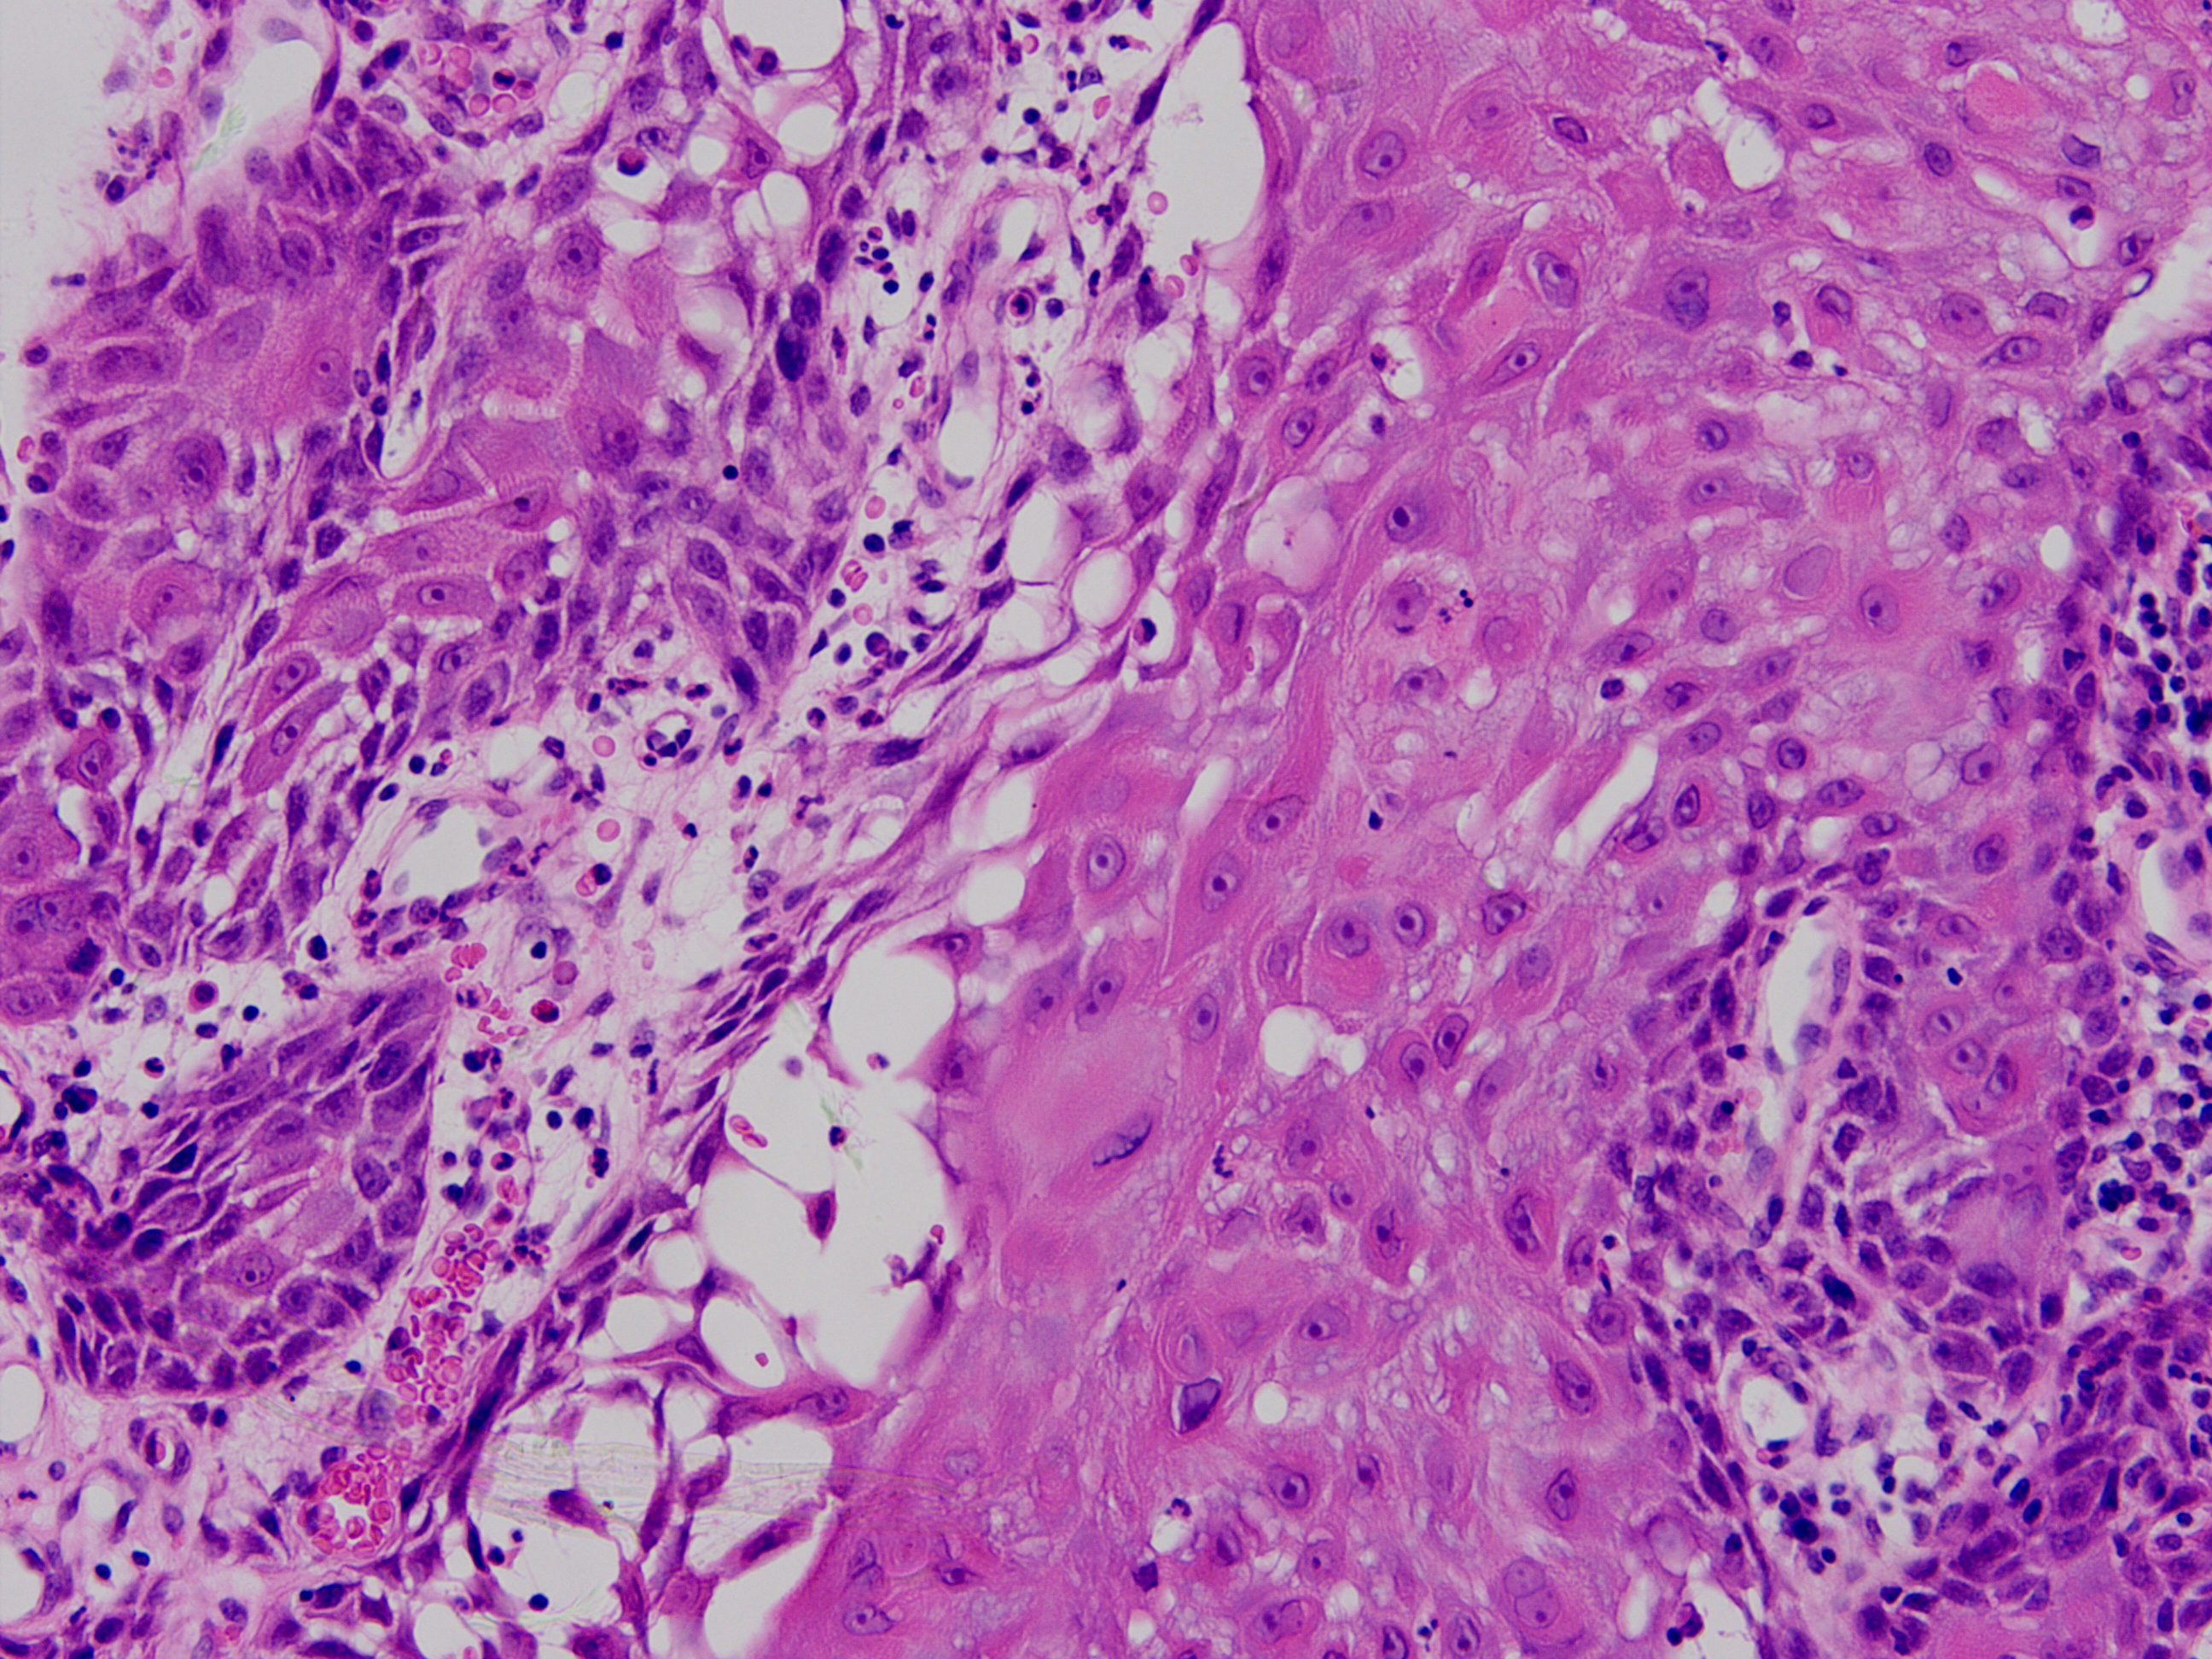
Image 1: H&E stain, 20x objective.
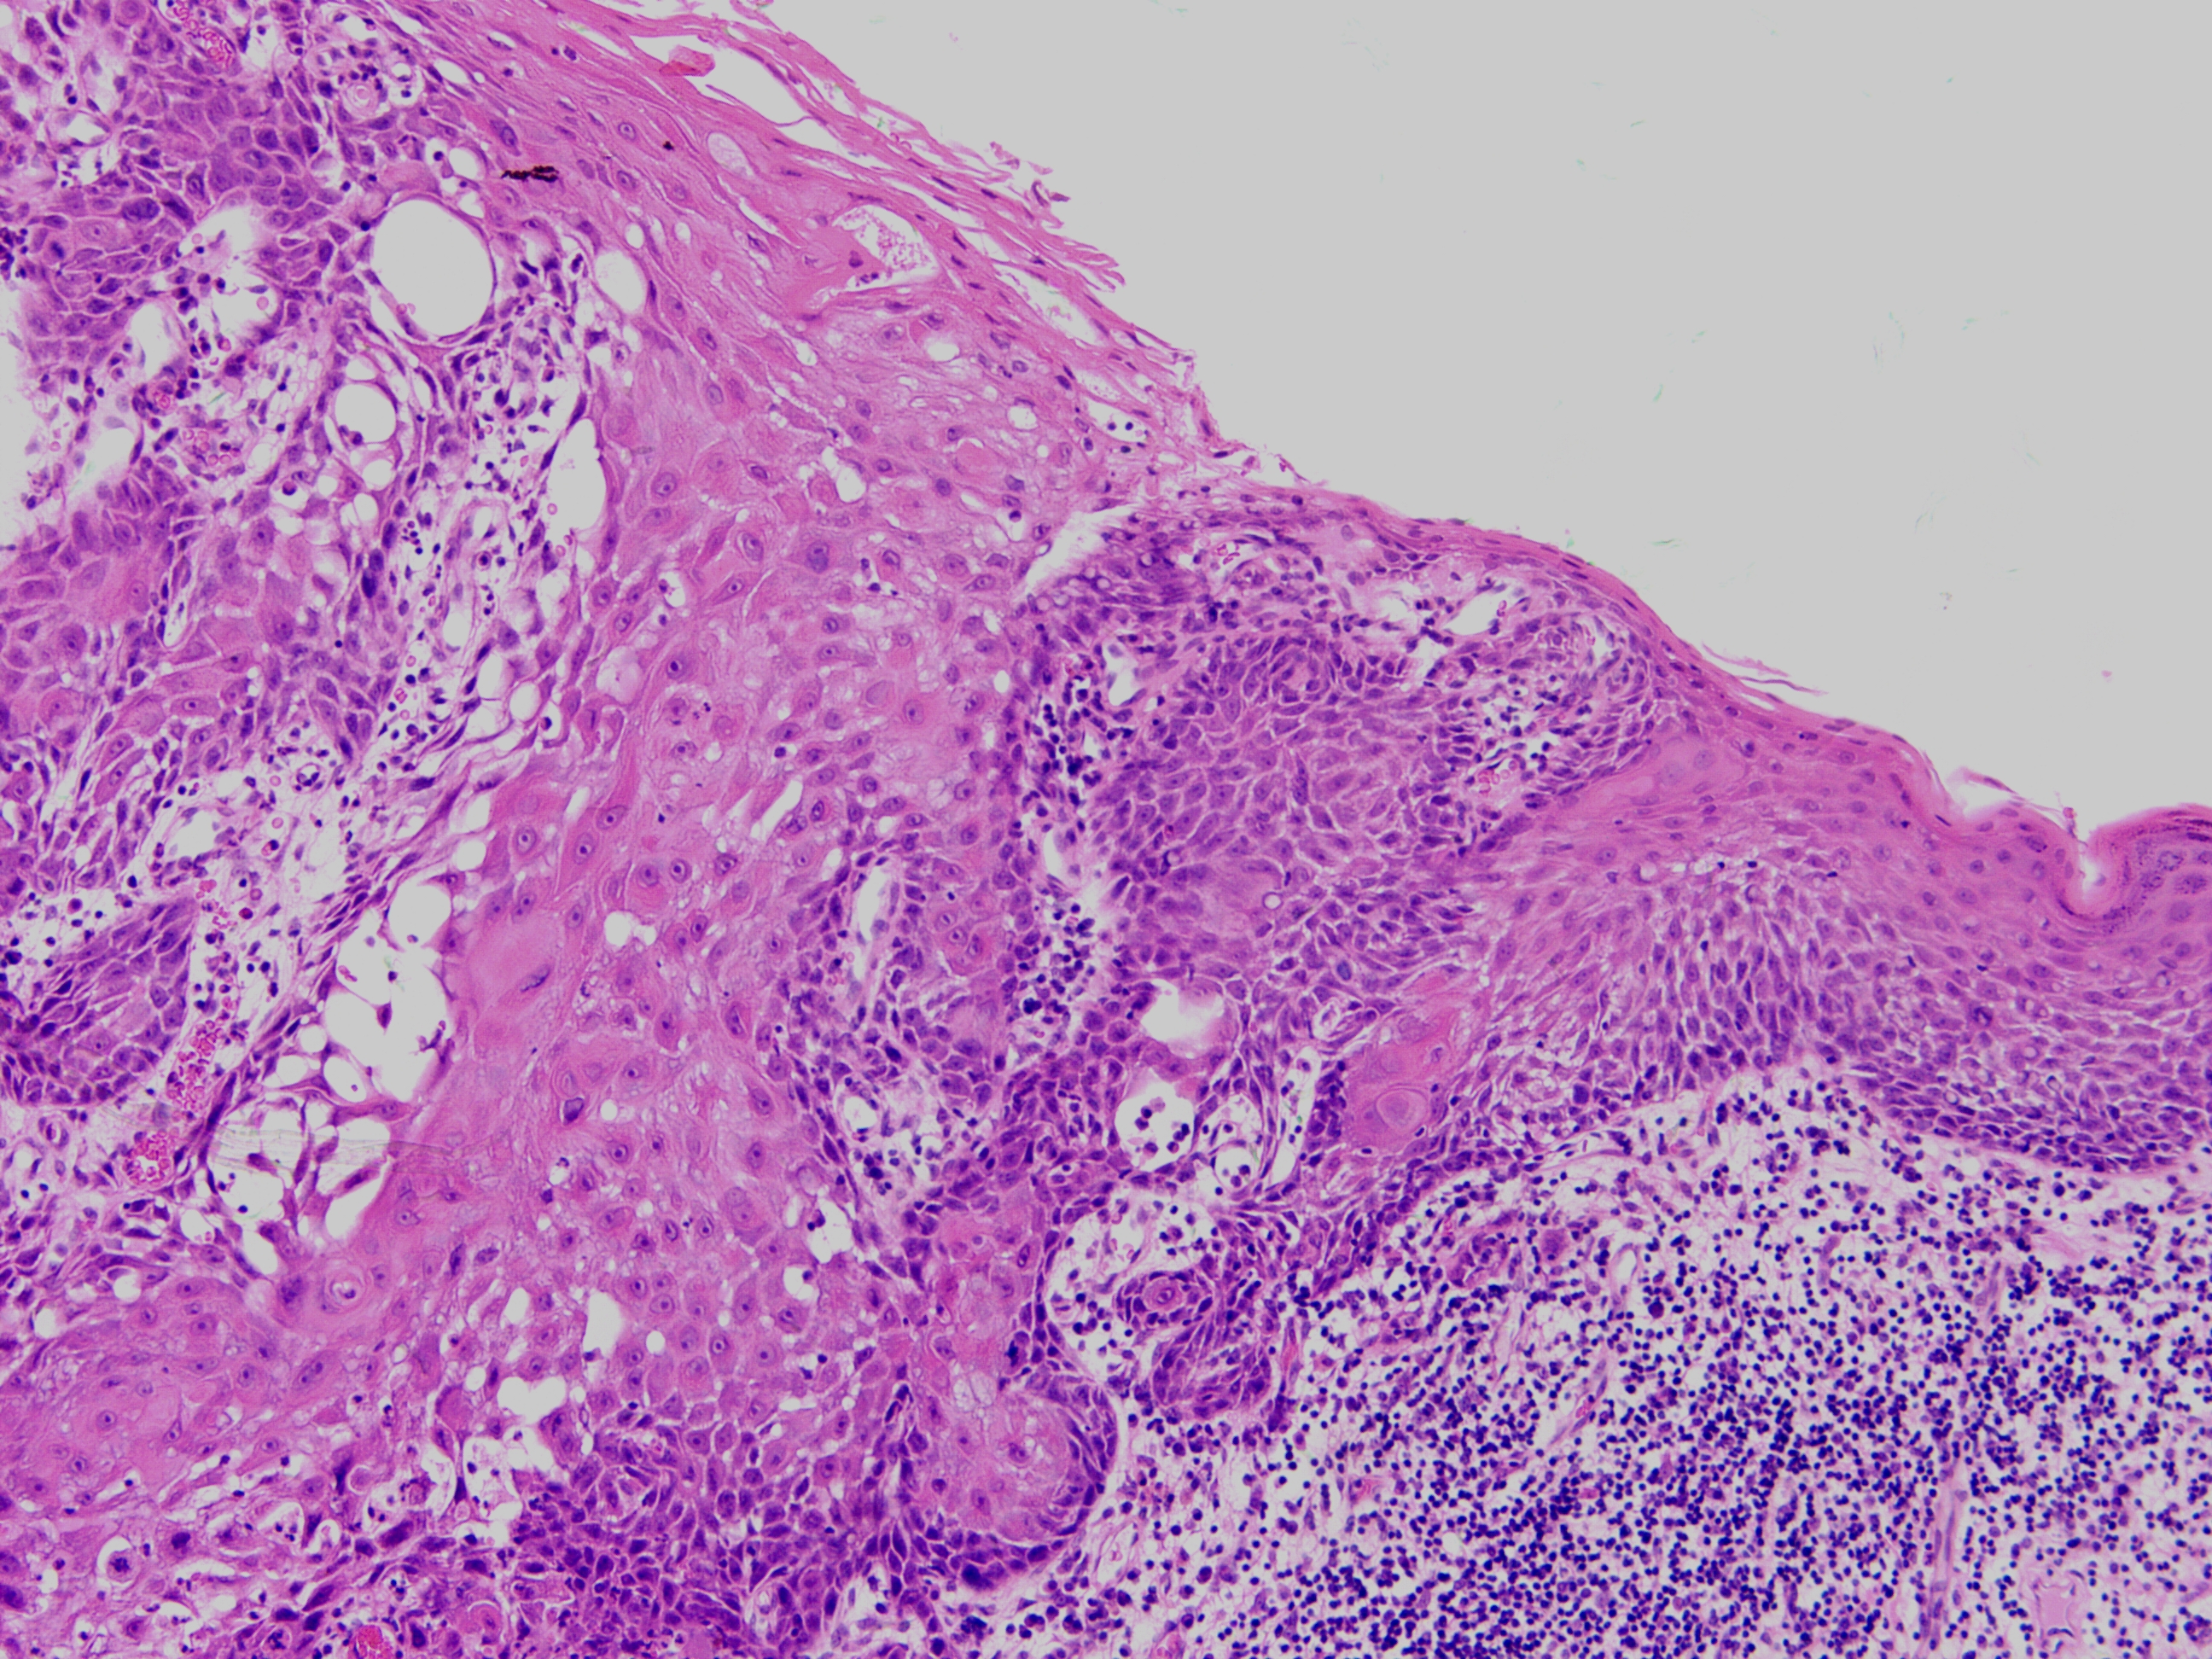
Image 2: H&E stain, 10x objective.
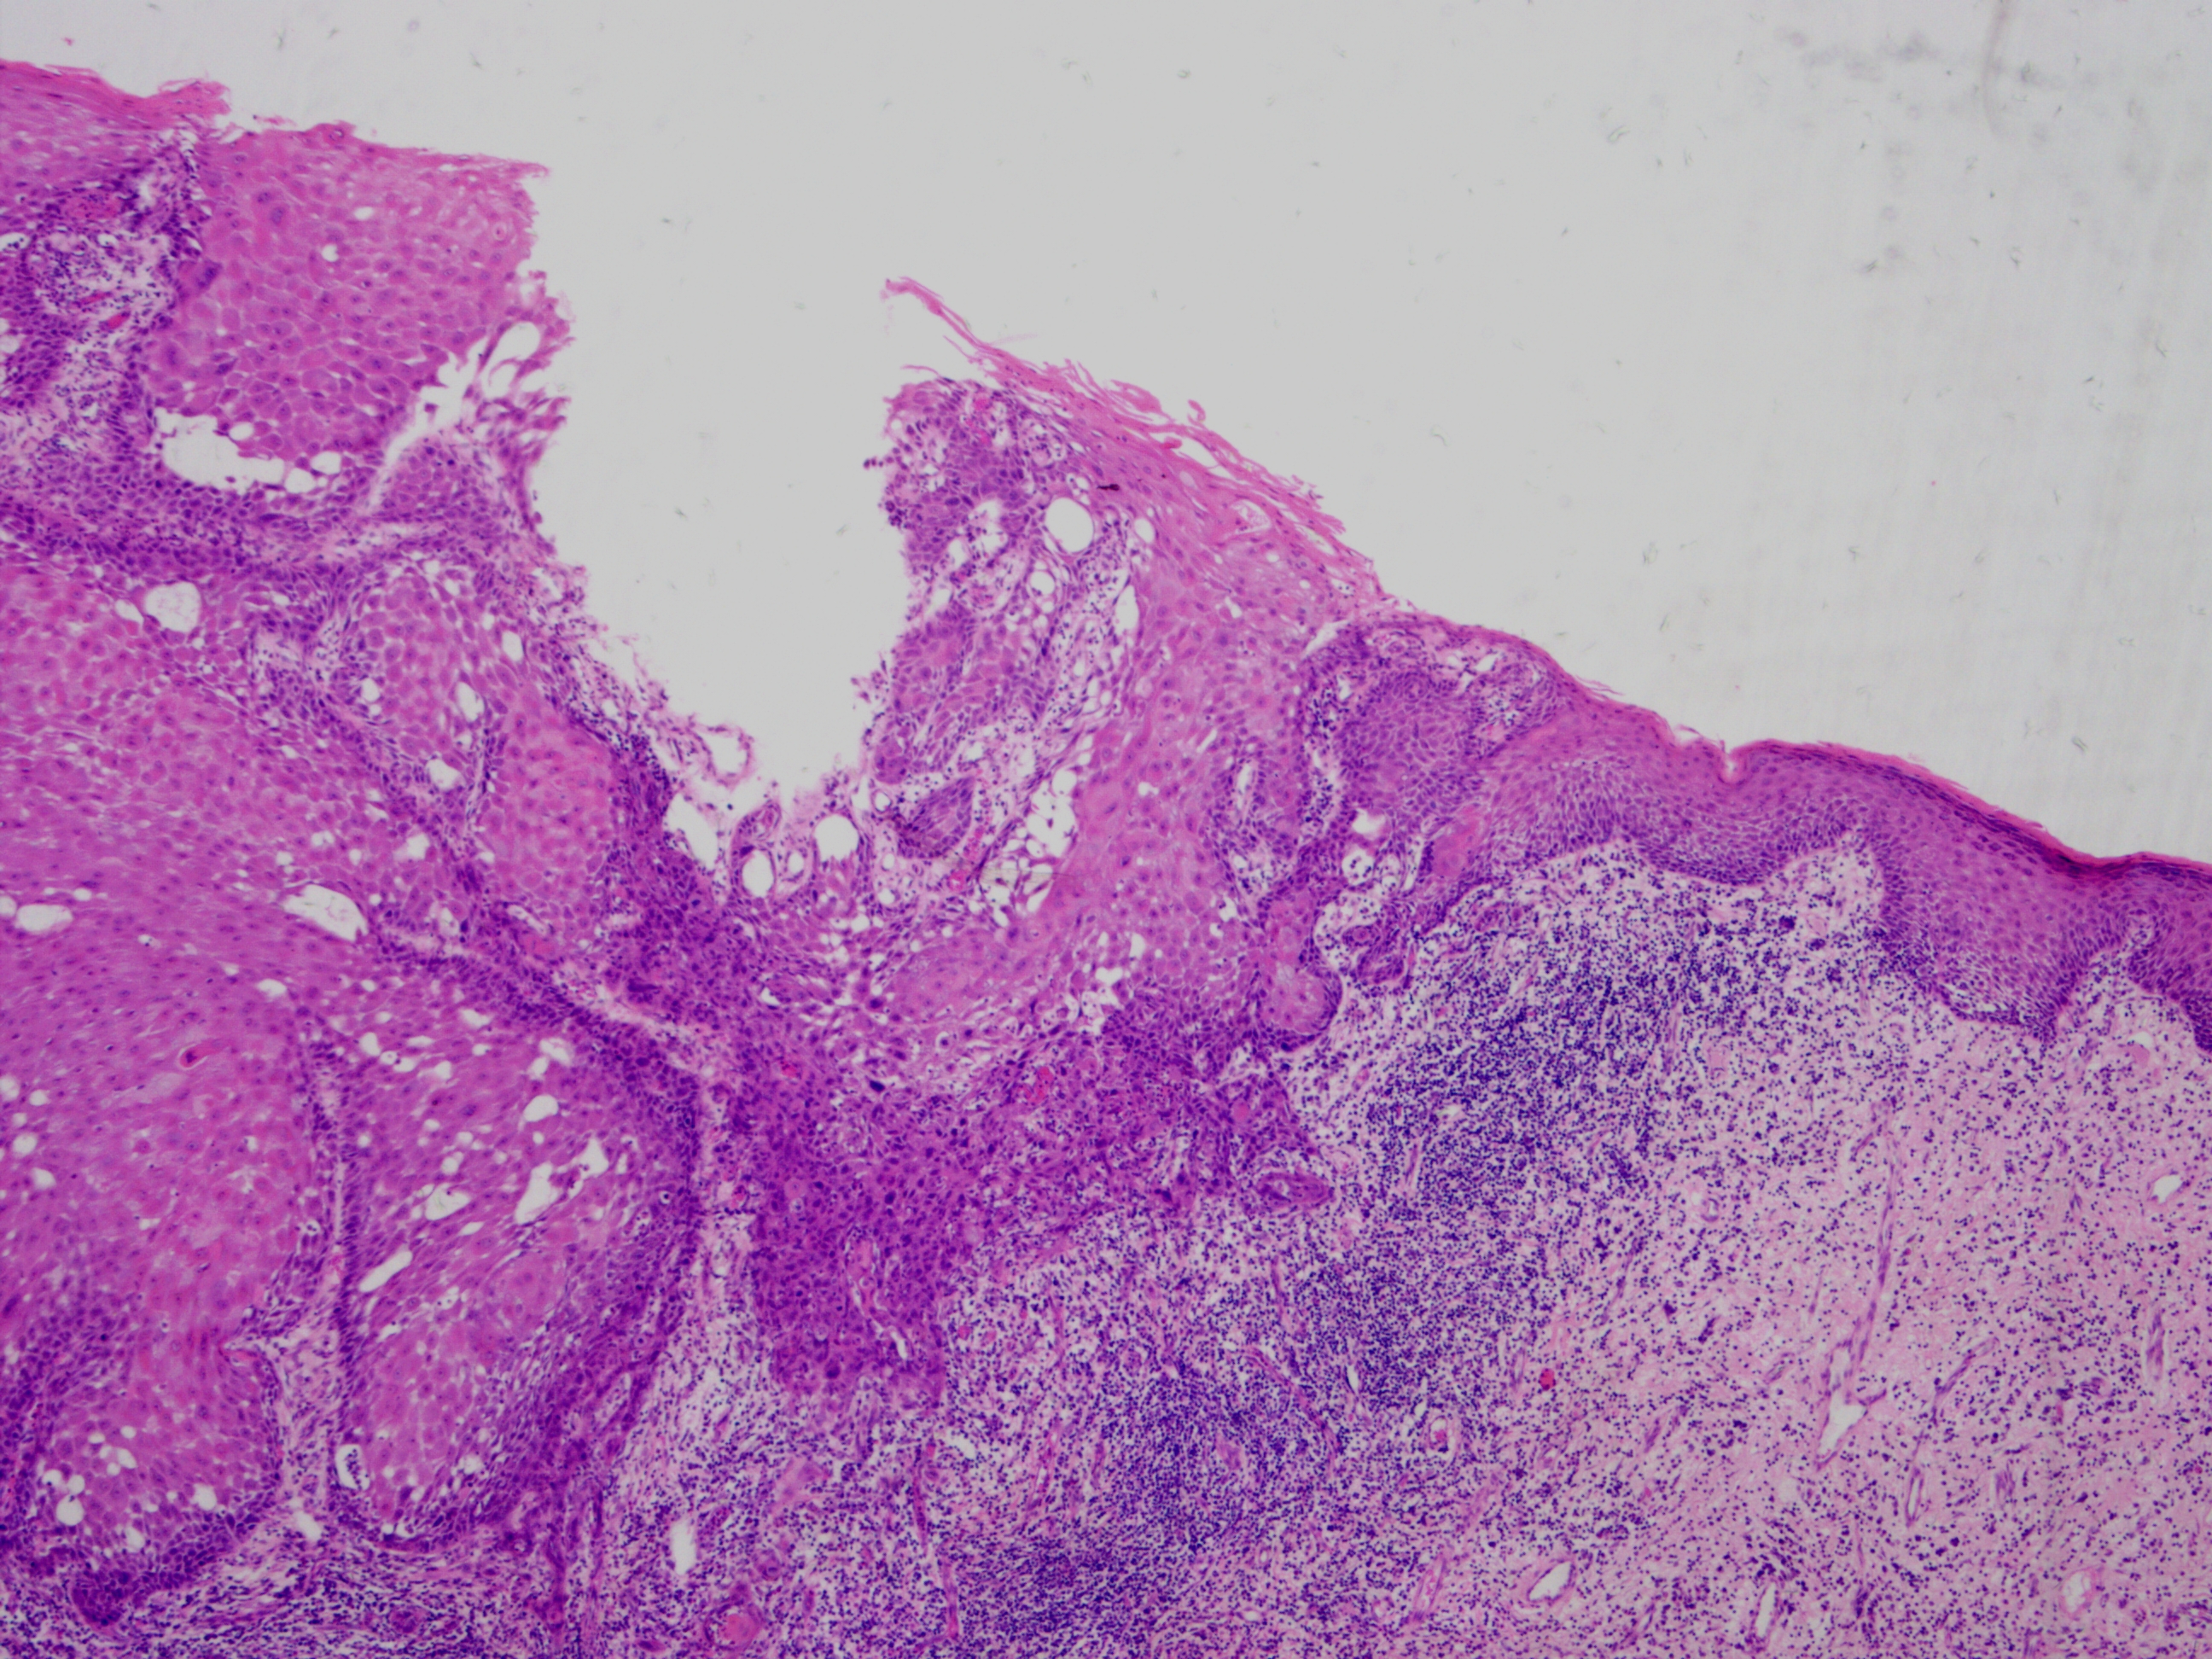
Image 3: H&E stain, 4x objective.
H&E section from the tongue showing the tumor.
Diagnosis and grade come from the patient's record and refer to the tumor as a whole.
The recorded diagnosis is squamous cell carcinoma (SCC), moderately differentiated.